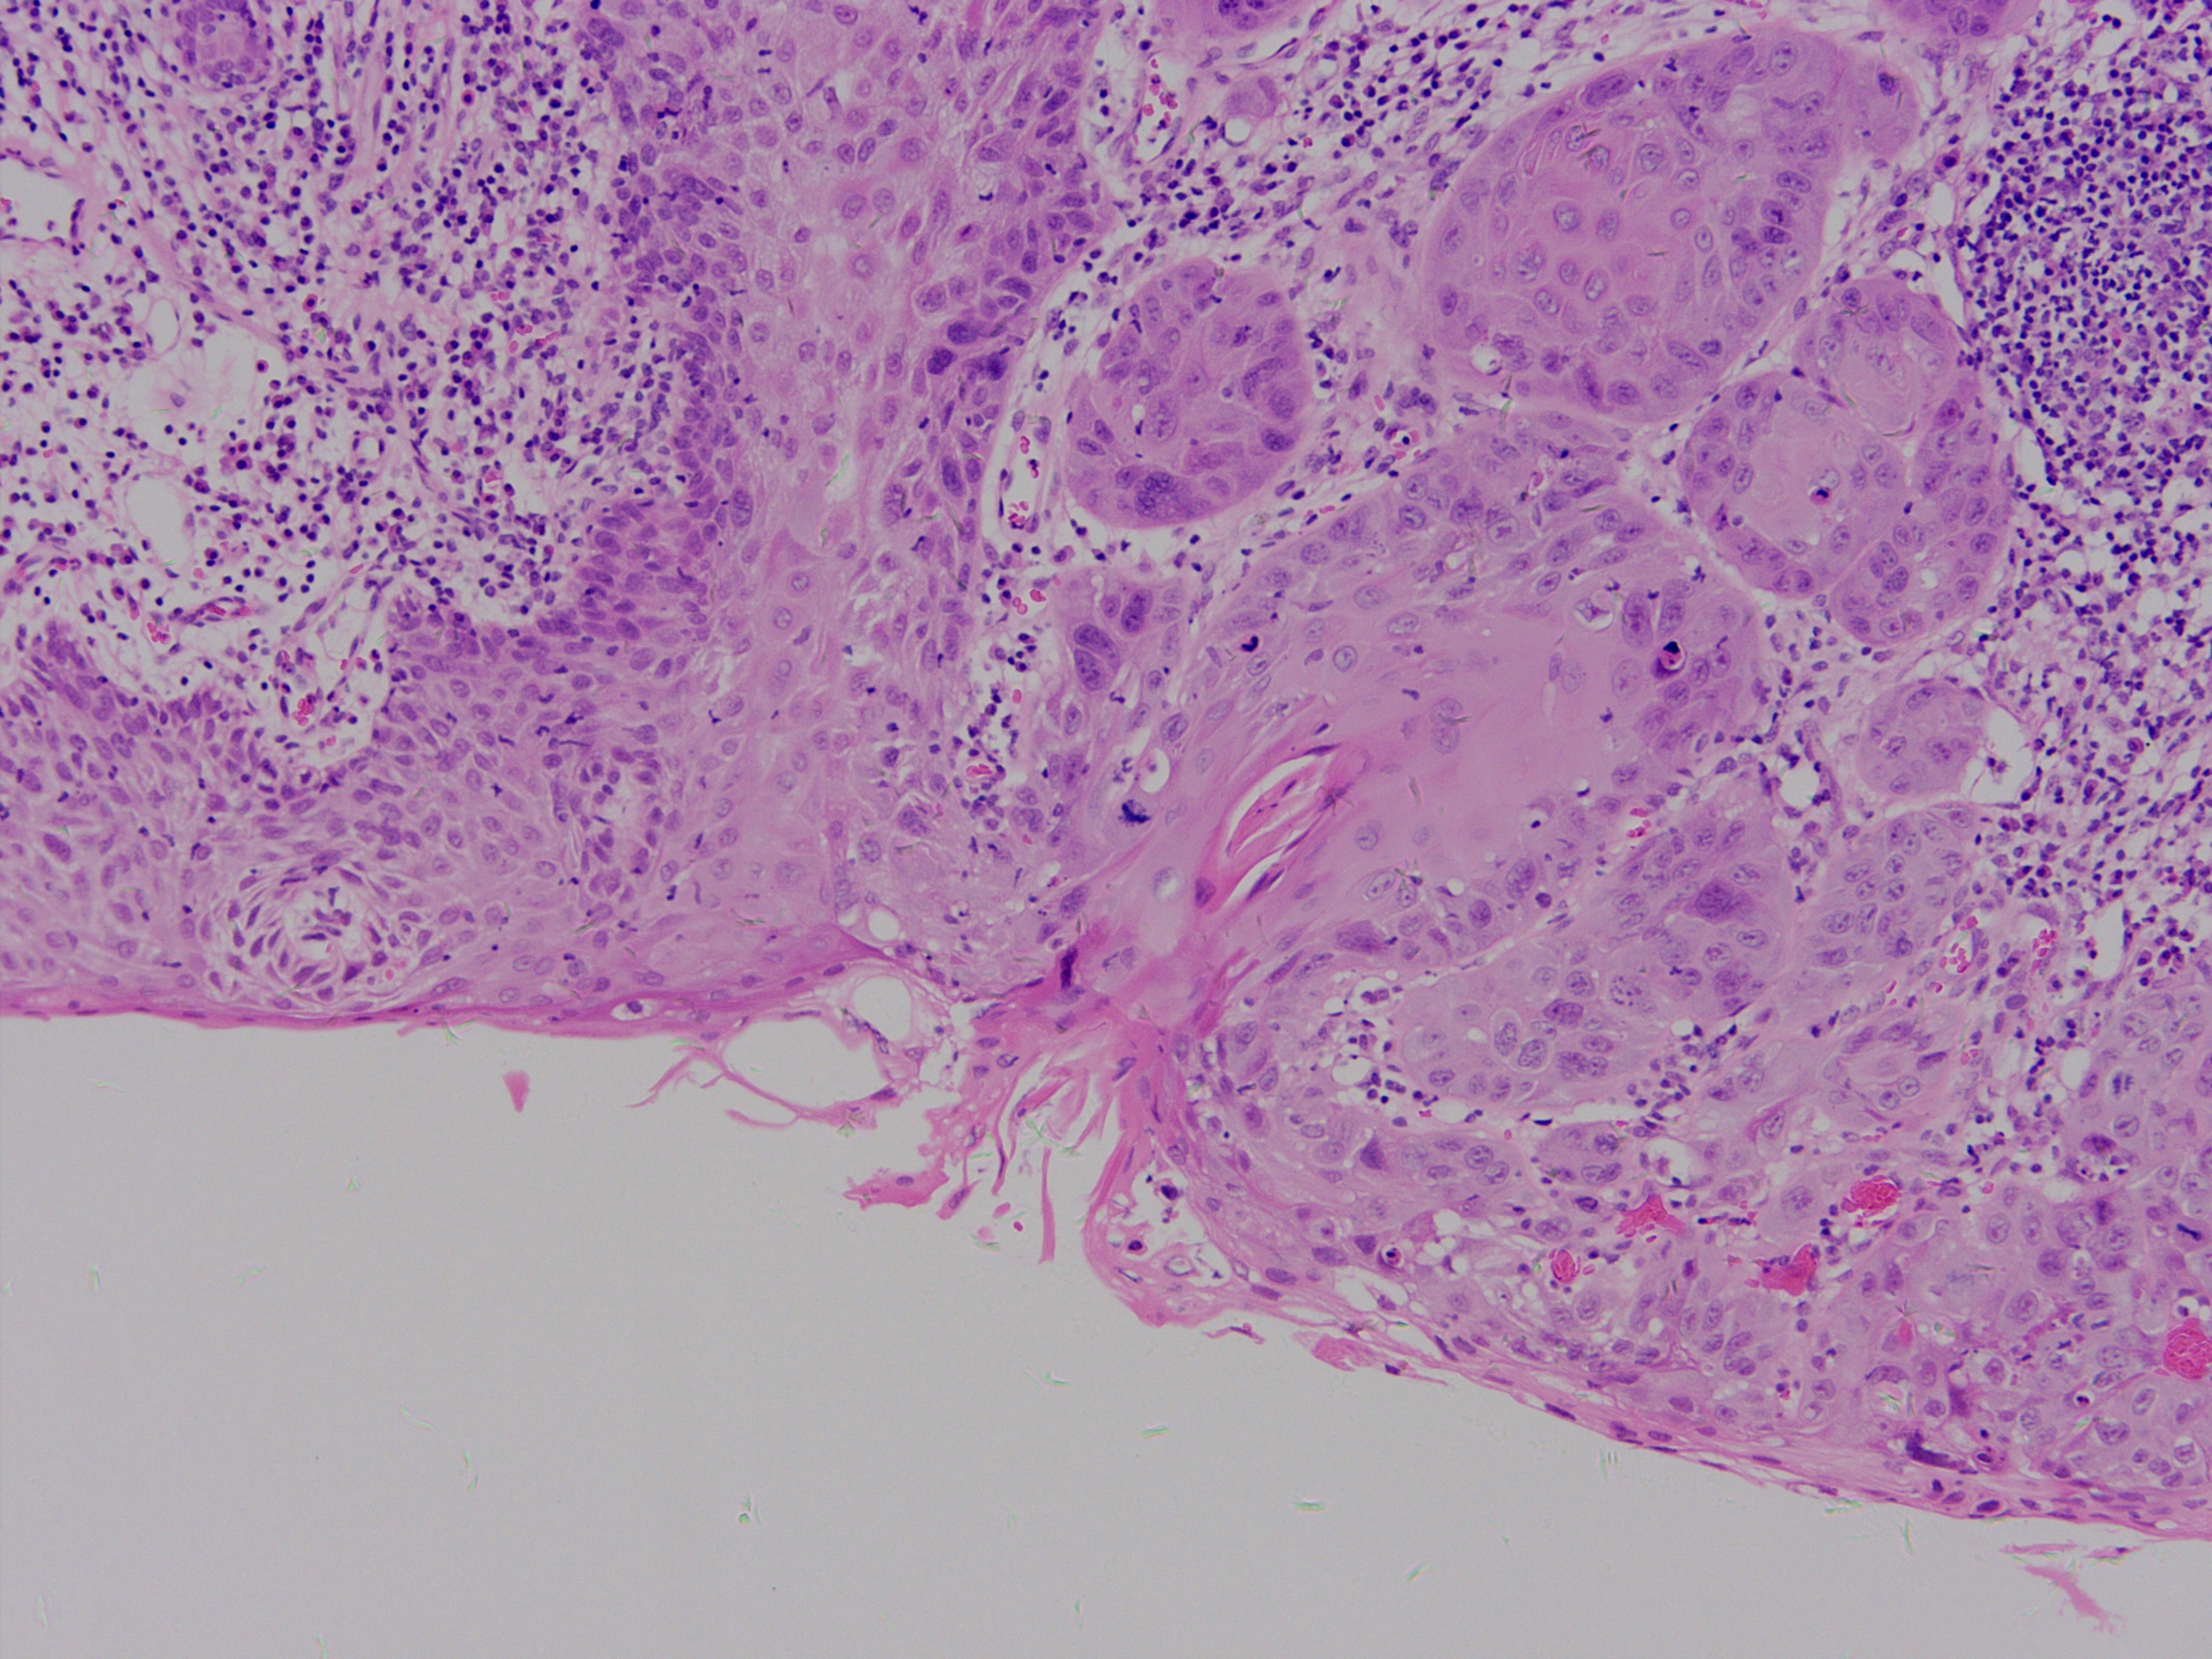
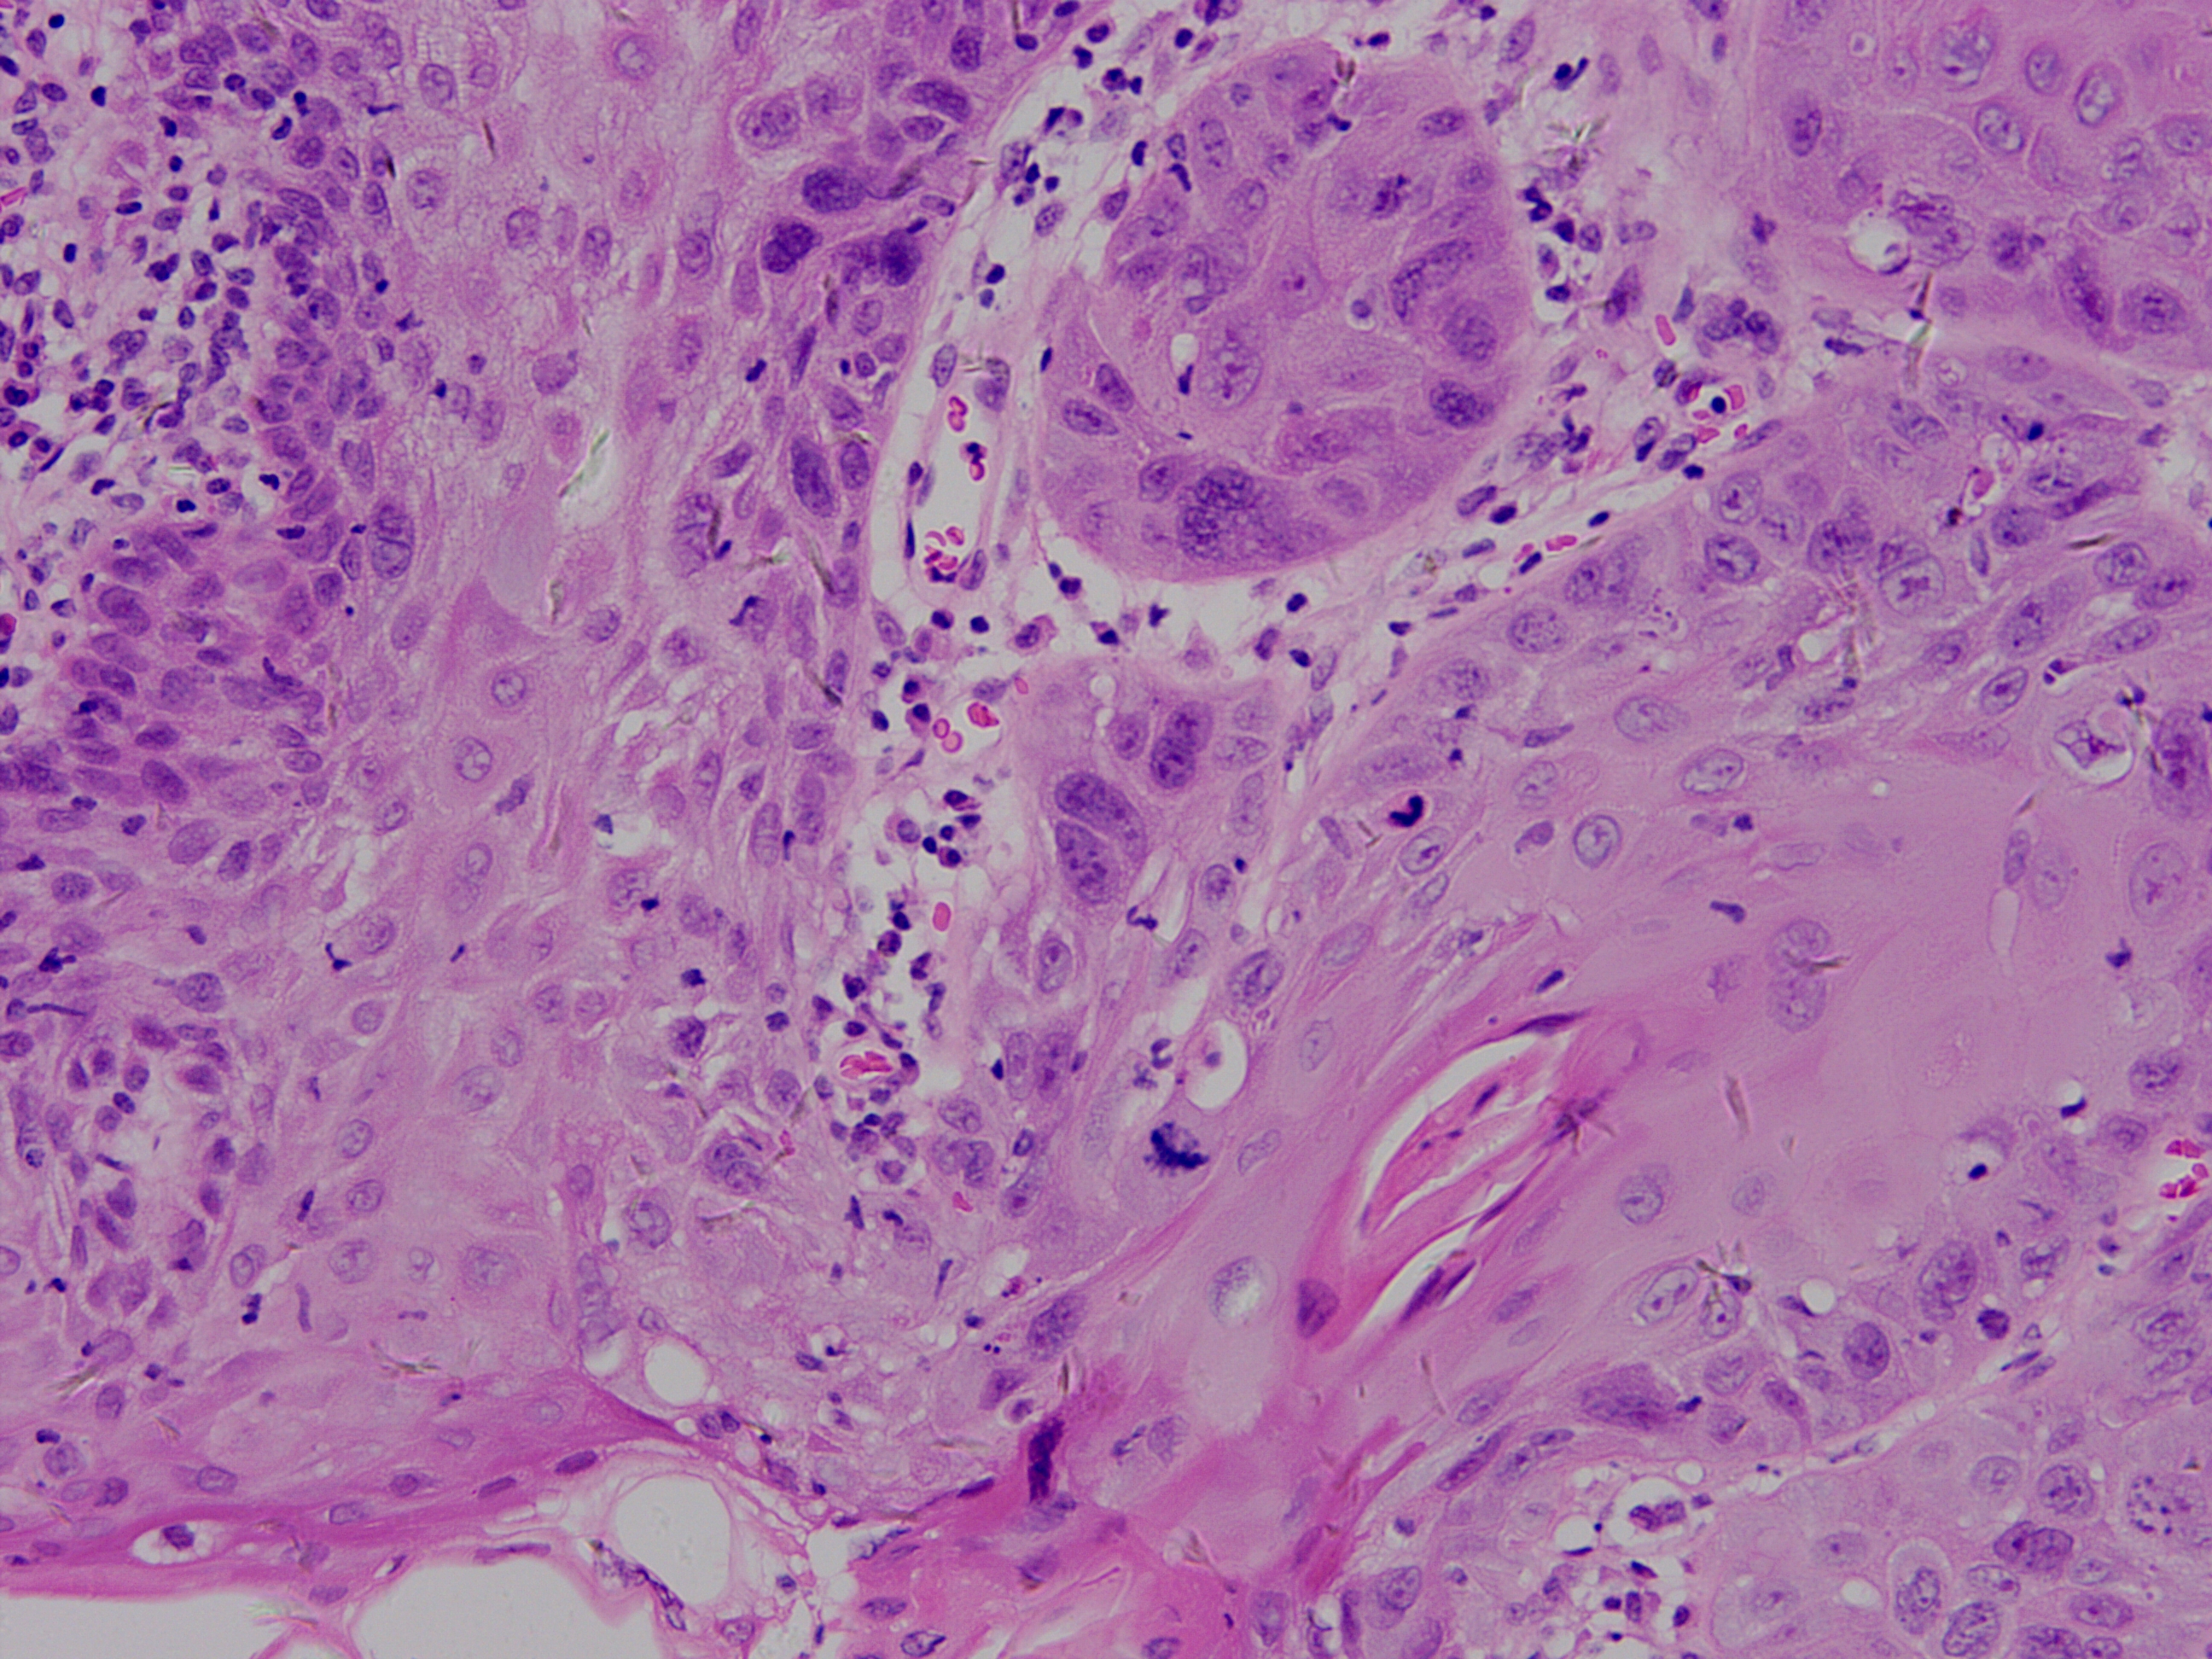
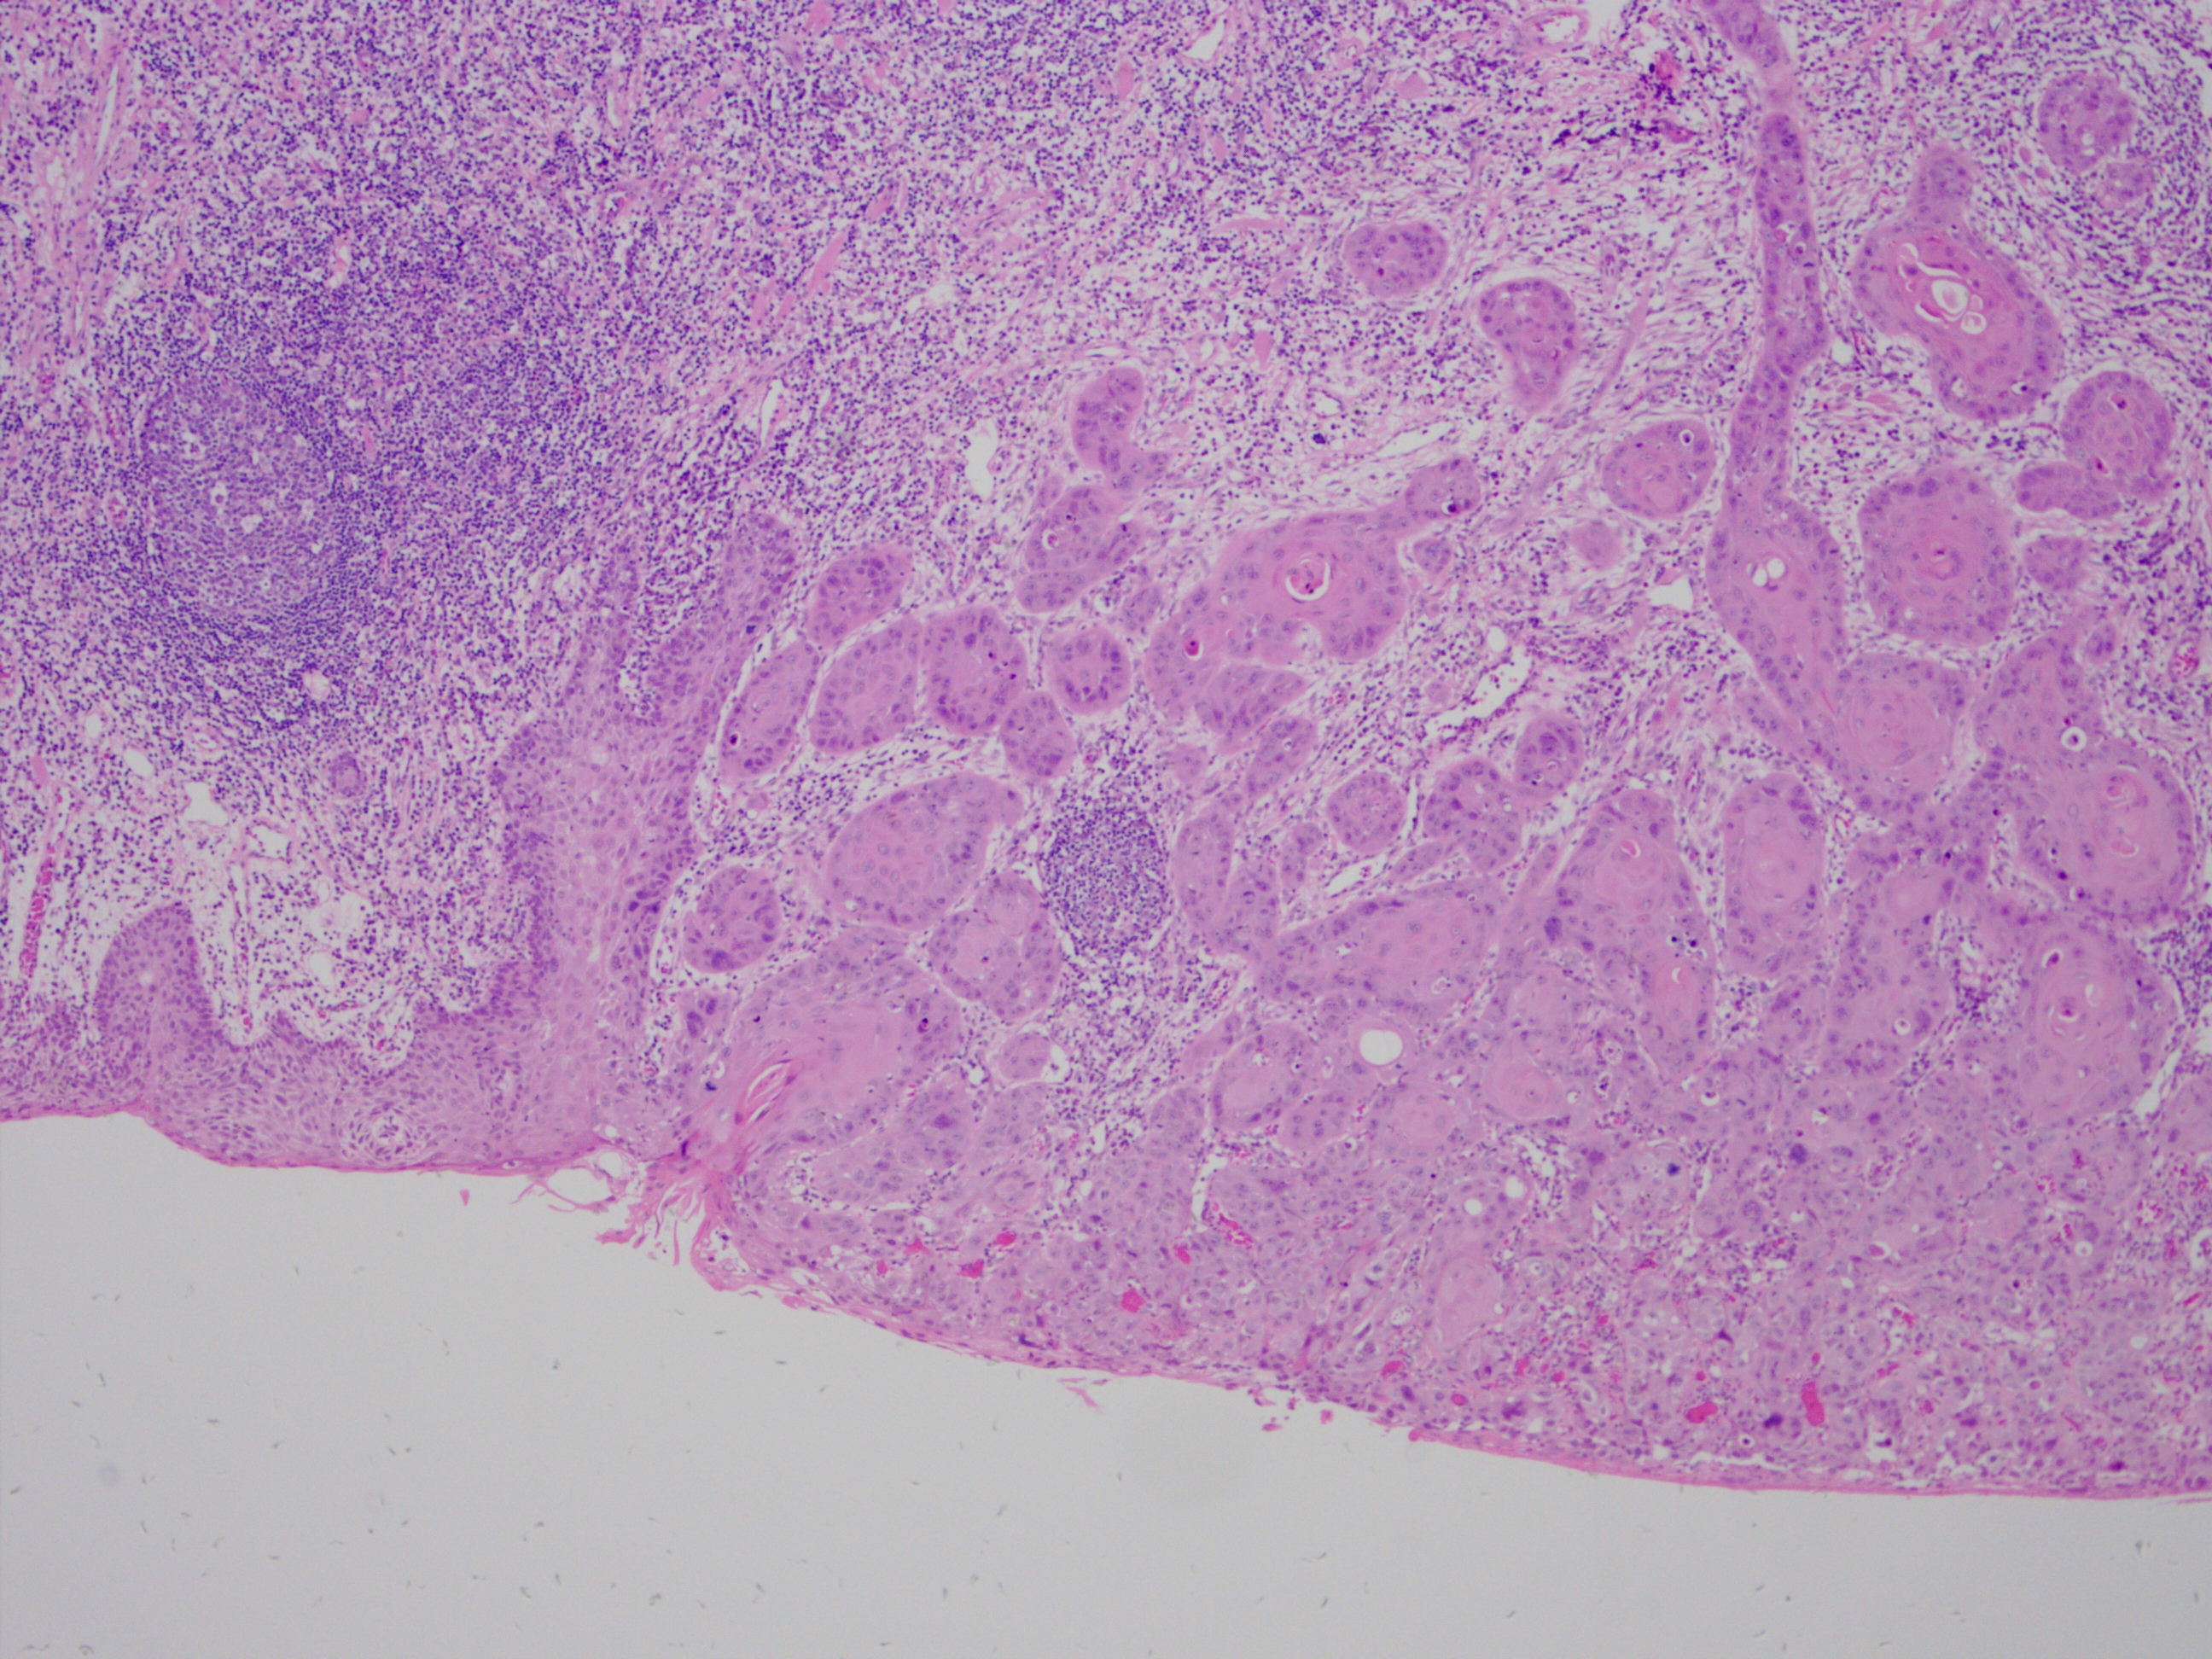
Histology of a lesion of the tongue (H&E). The pathologist photographed the lesion at ×100, ×200 and ×40, in that order.
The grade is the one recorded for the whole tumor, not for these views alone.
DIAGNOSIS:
Moderately differentiated oral squamous cell carcinoma.